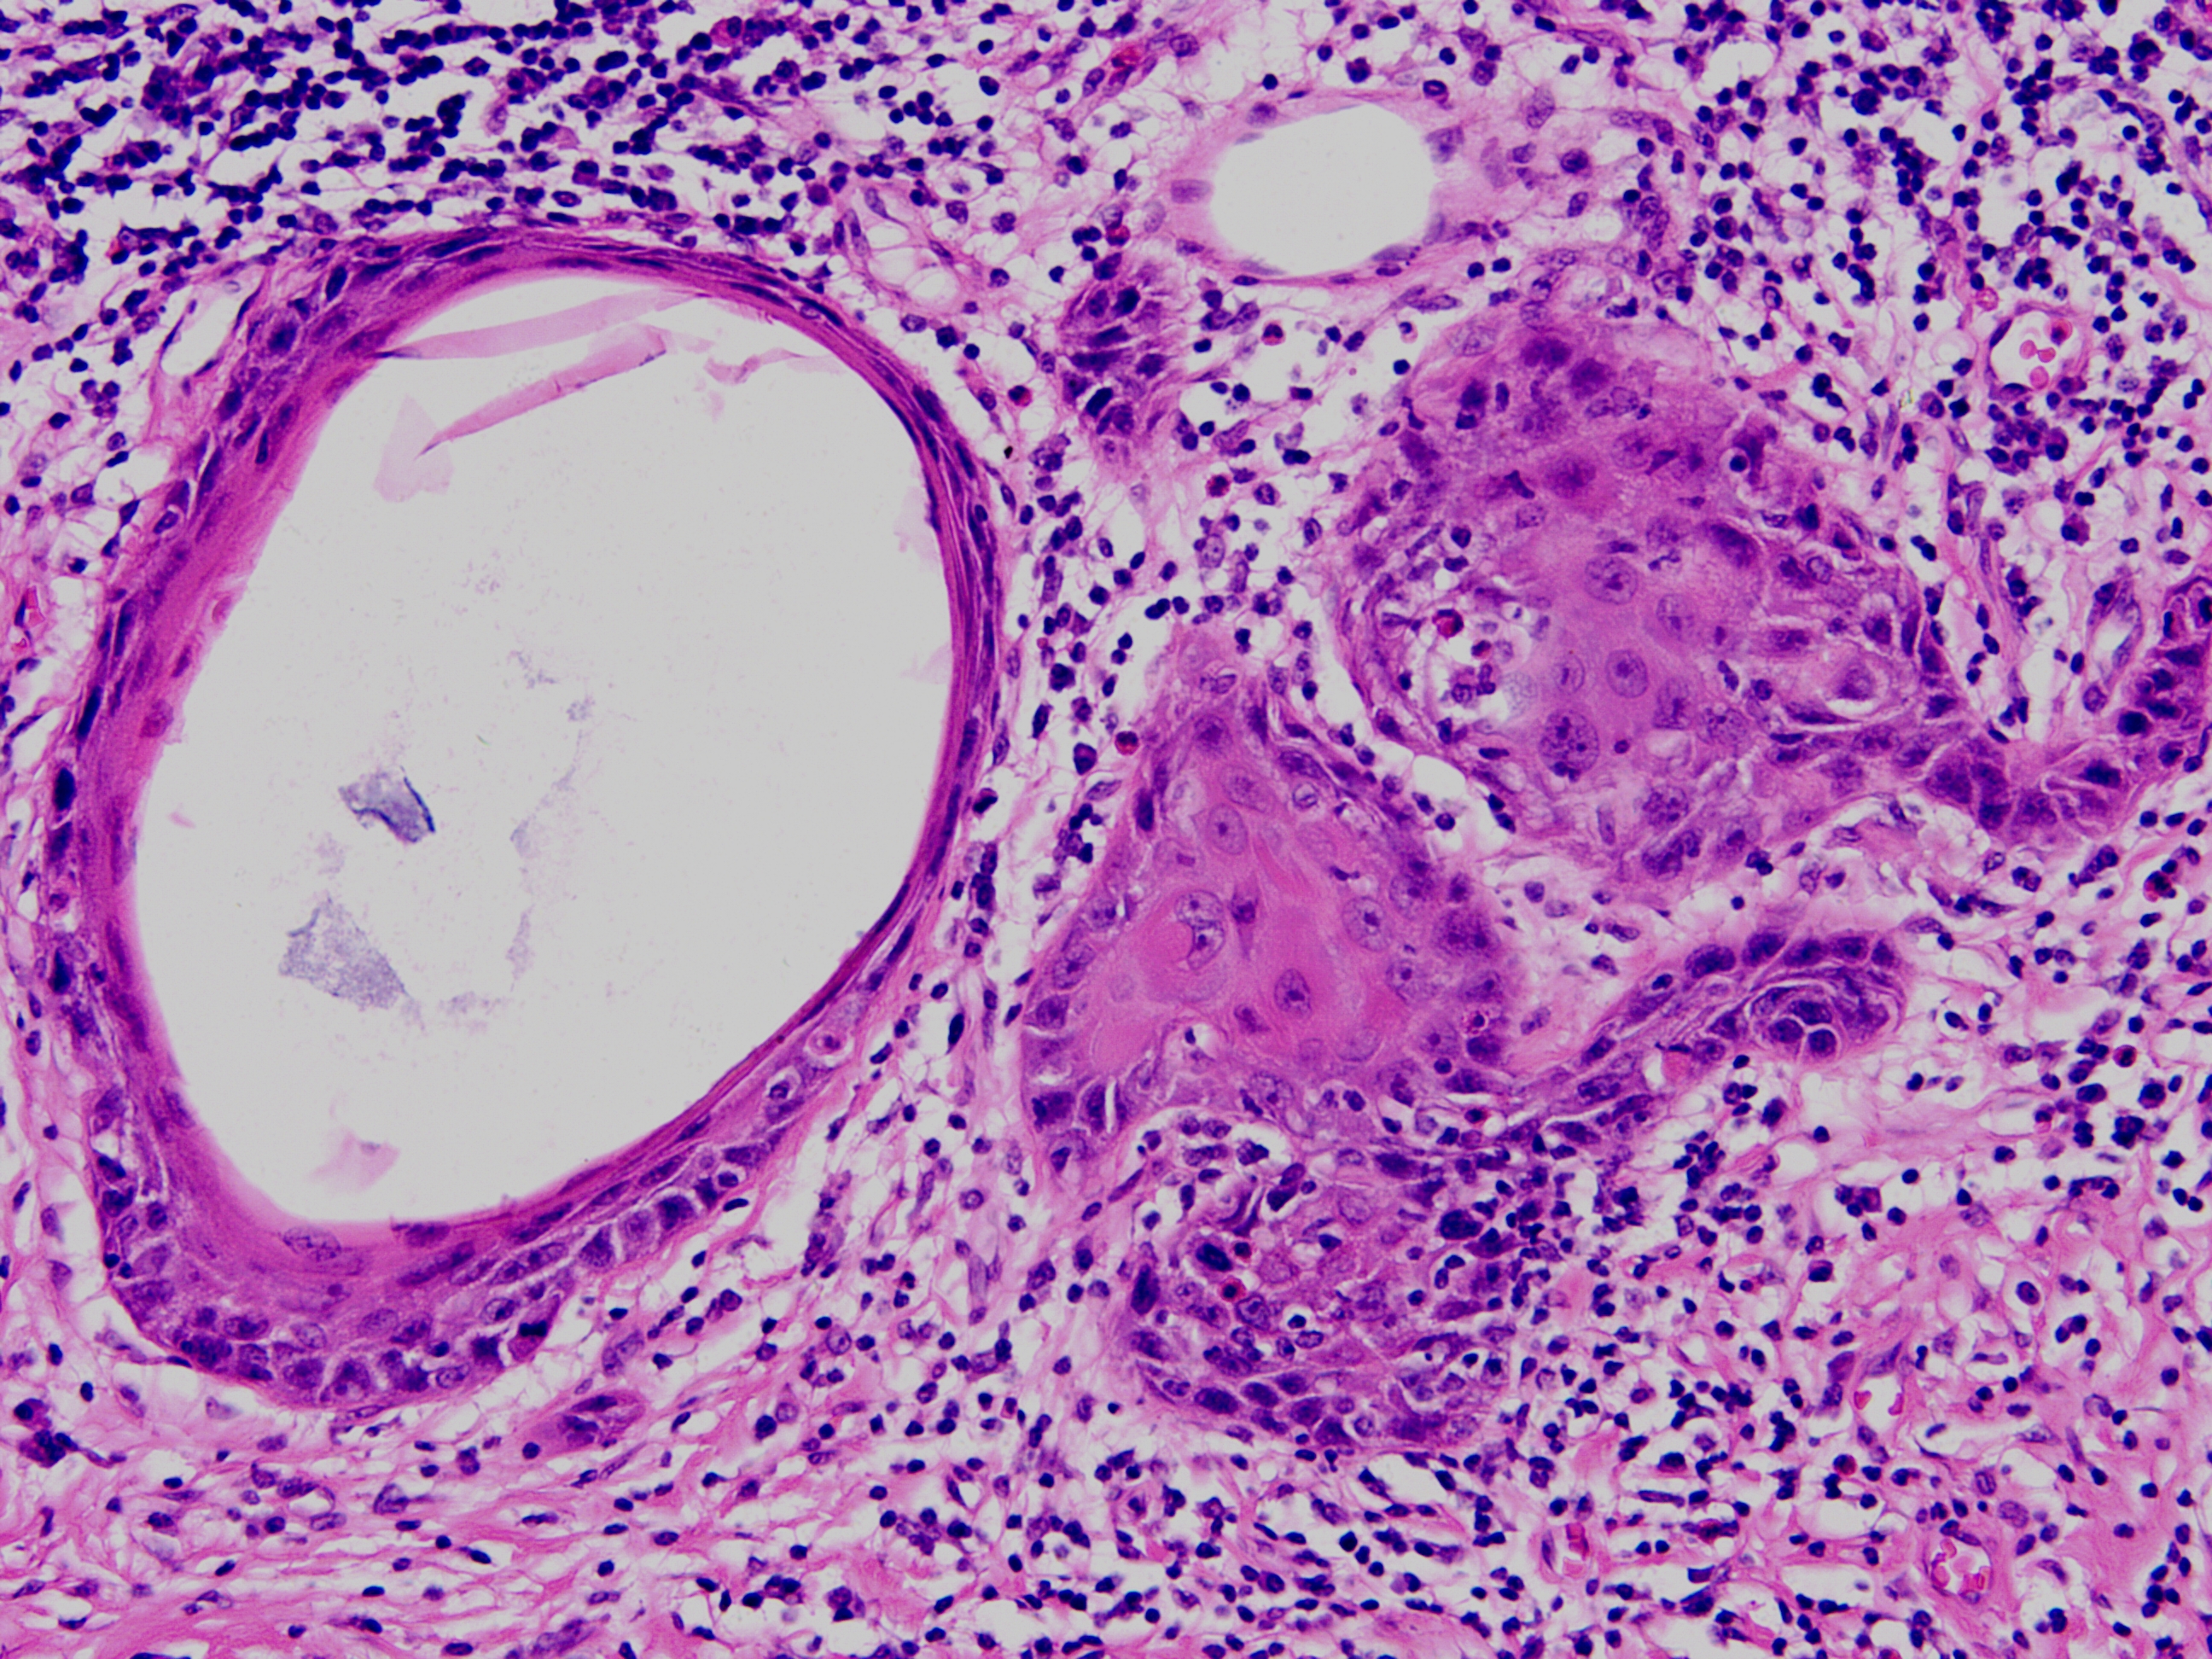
Above: original magnification ×200.
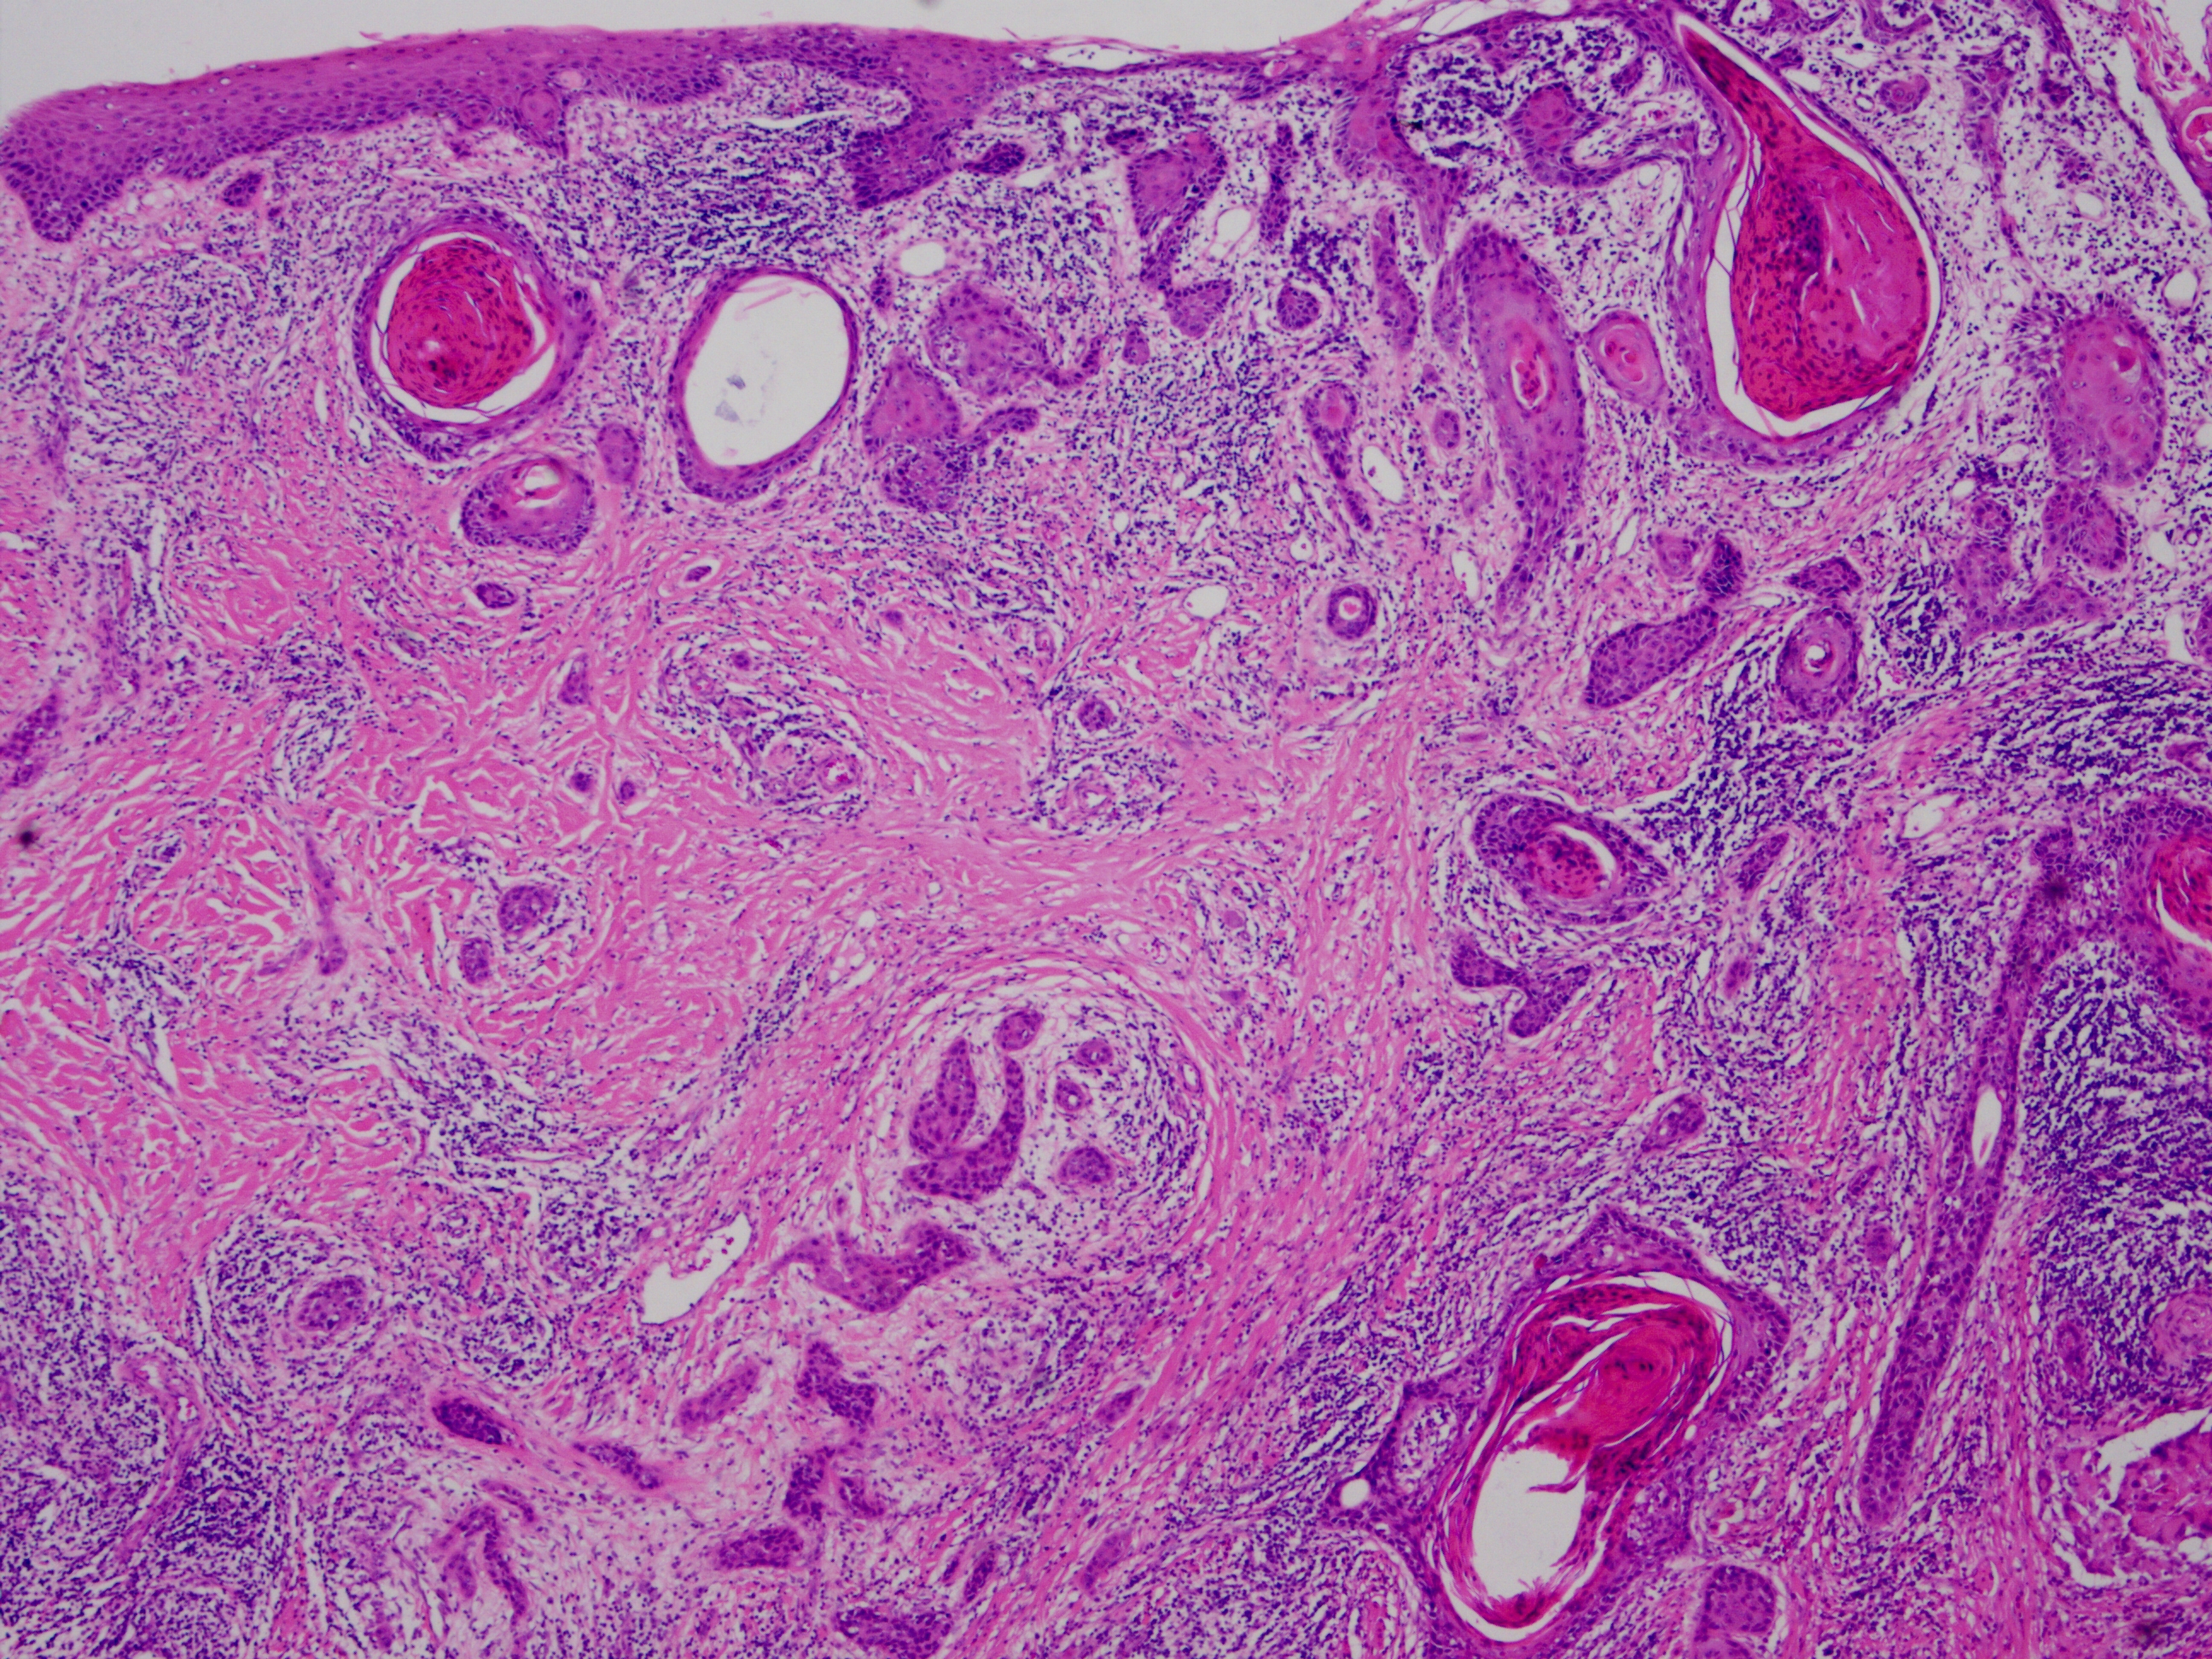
Above: original magnification ×40.
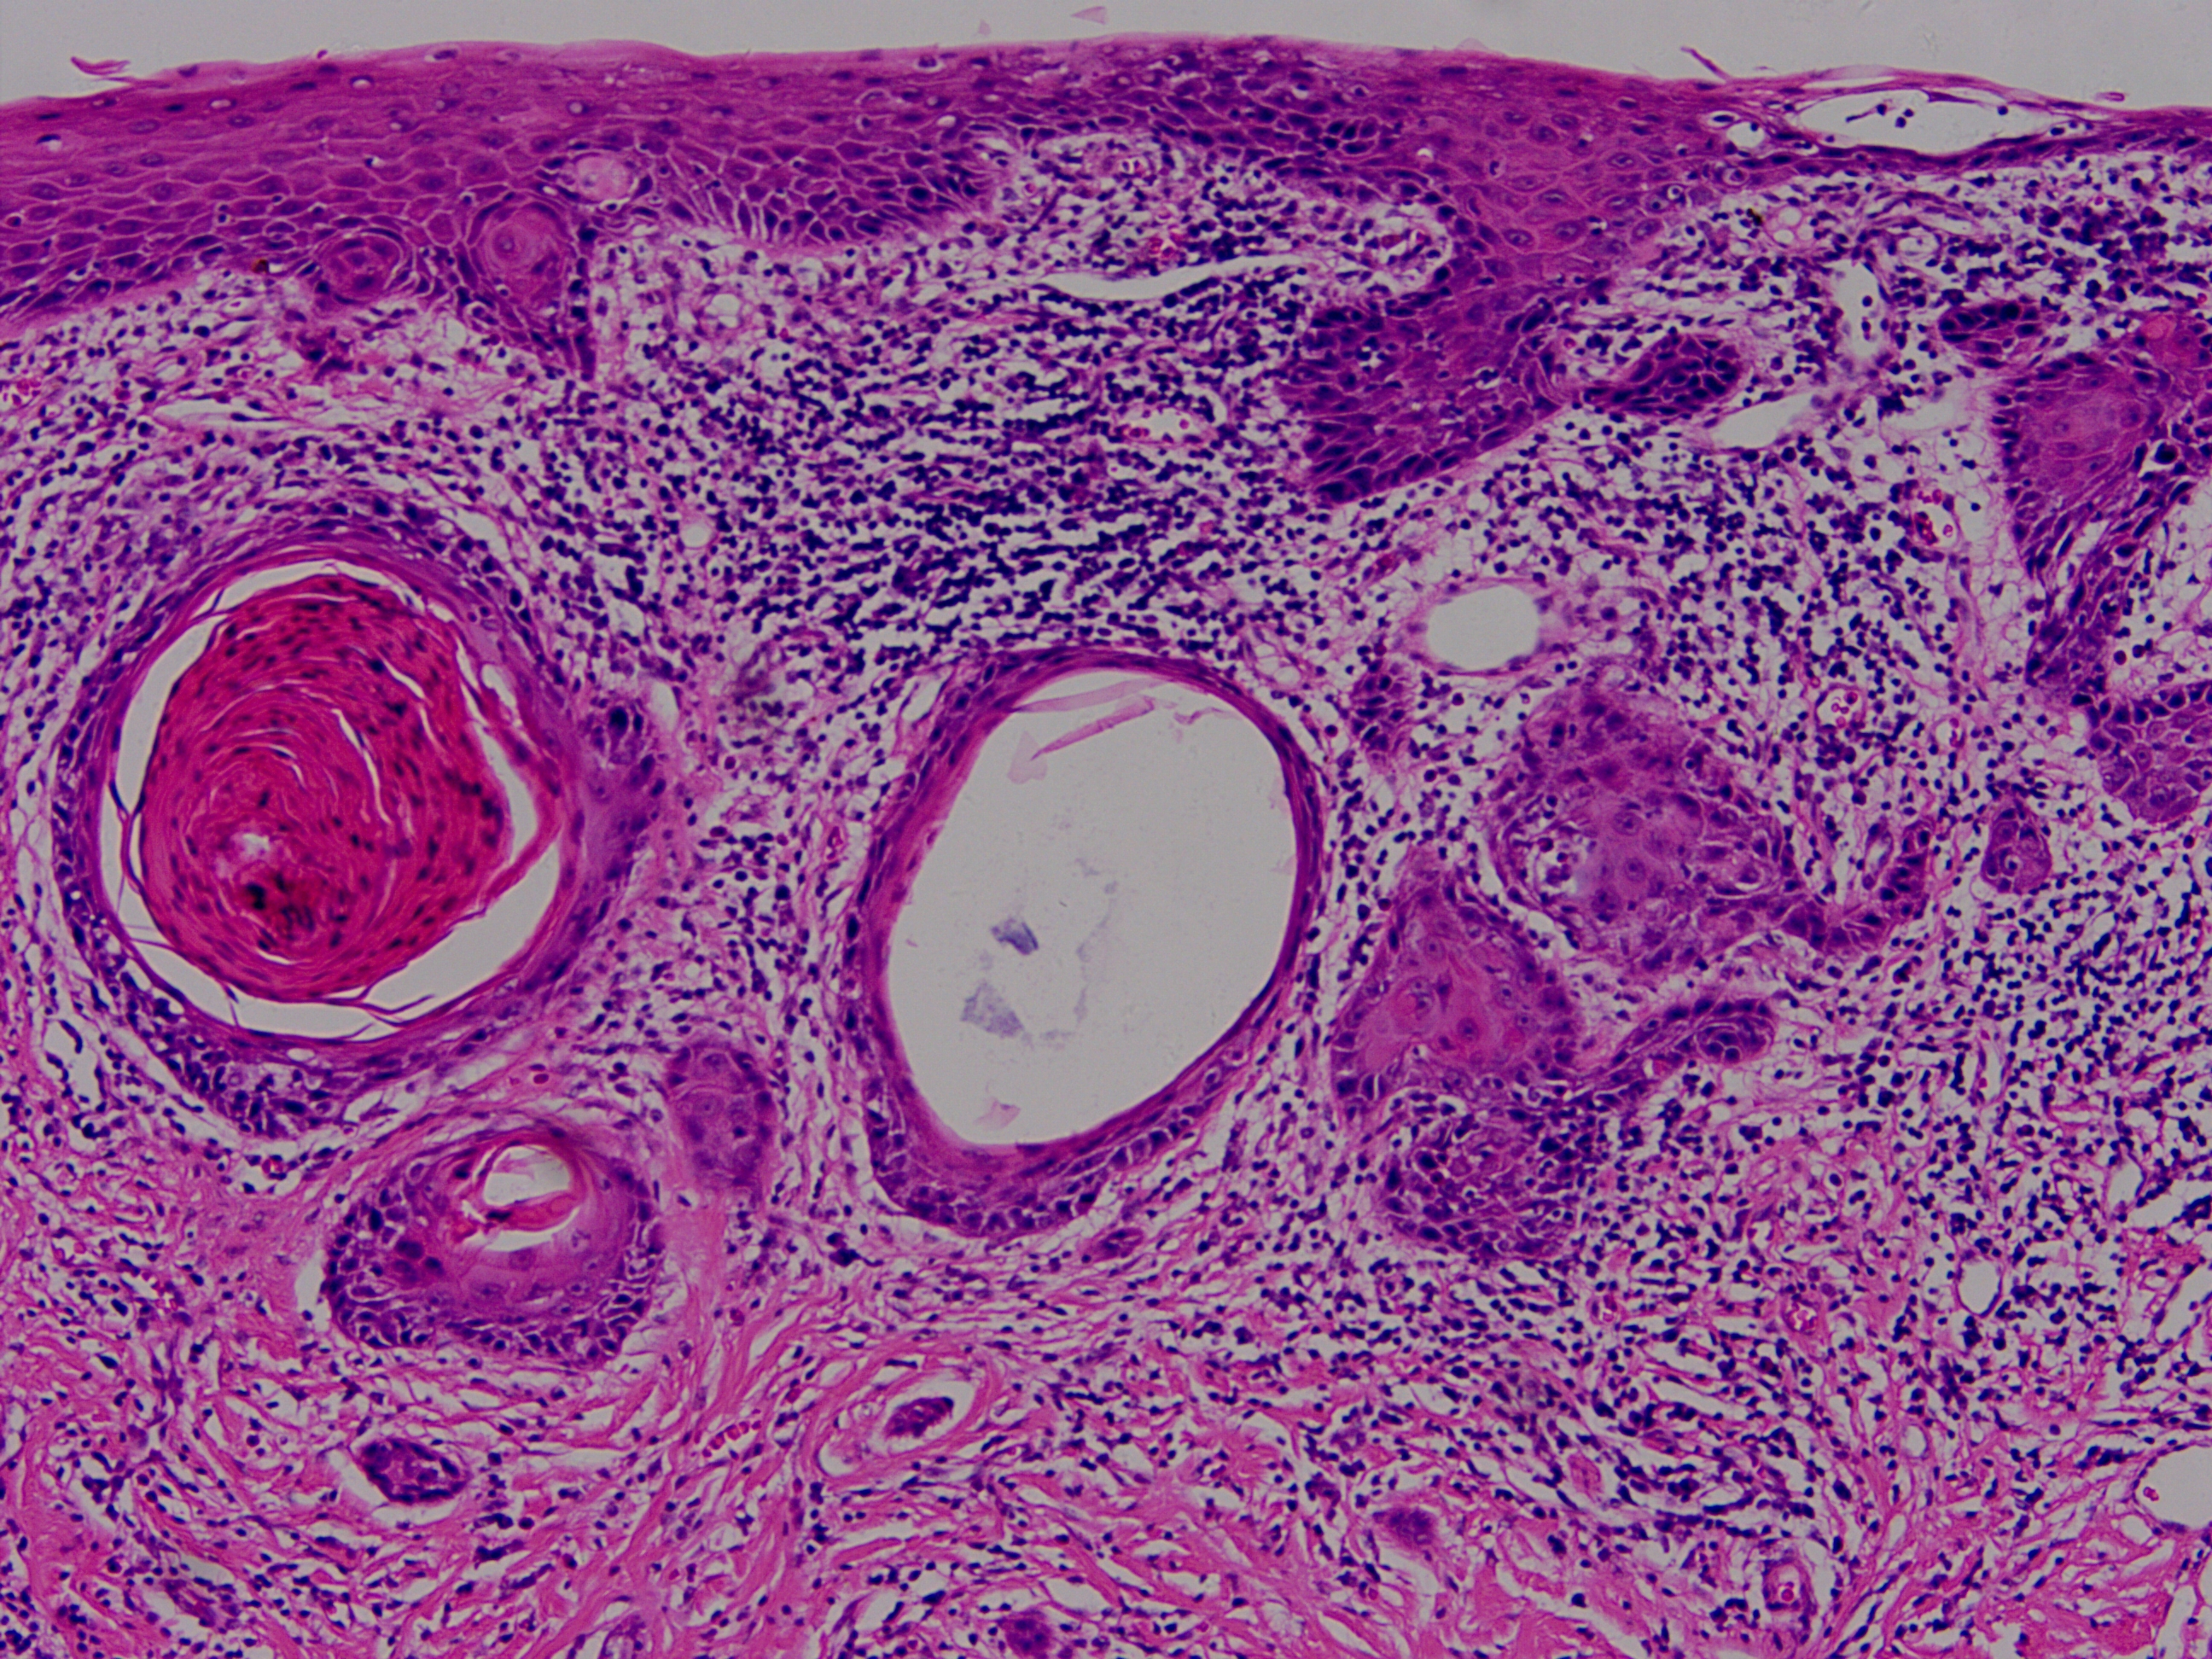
Above: original magnification ×100.
H&E section from the inner cheek showing the tumor.
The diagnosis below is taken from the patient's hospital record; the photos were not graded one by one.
The diagnosis is well differentiated squamous cell carcinoma of the buccal mucosa.